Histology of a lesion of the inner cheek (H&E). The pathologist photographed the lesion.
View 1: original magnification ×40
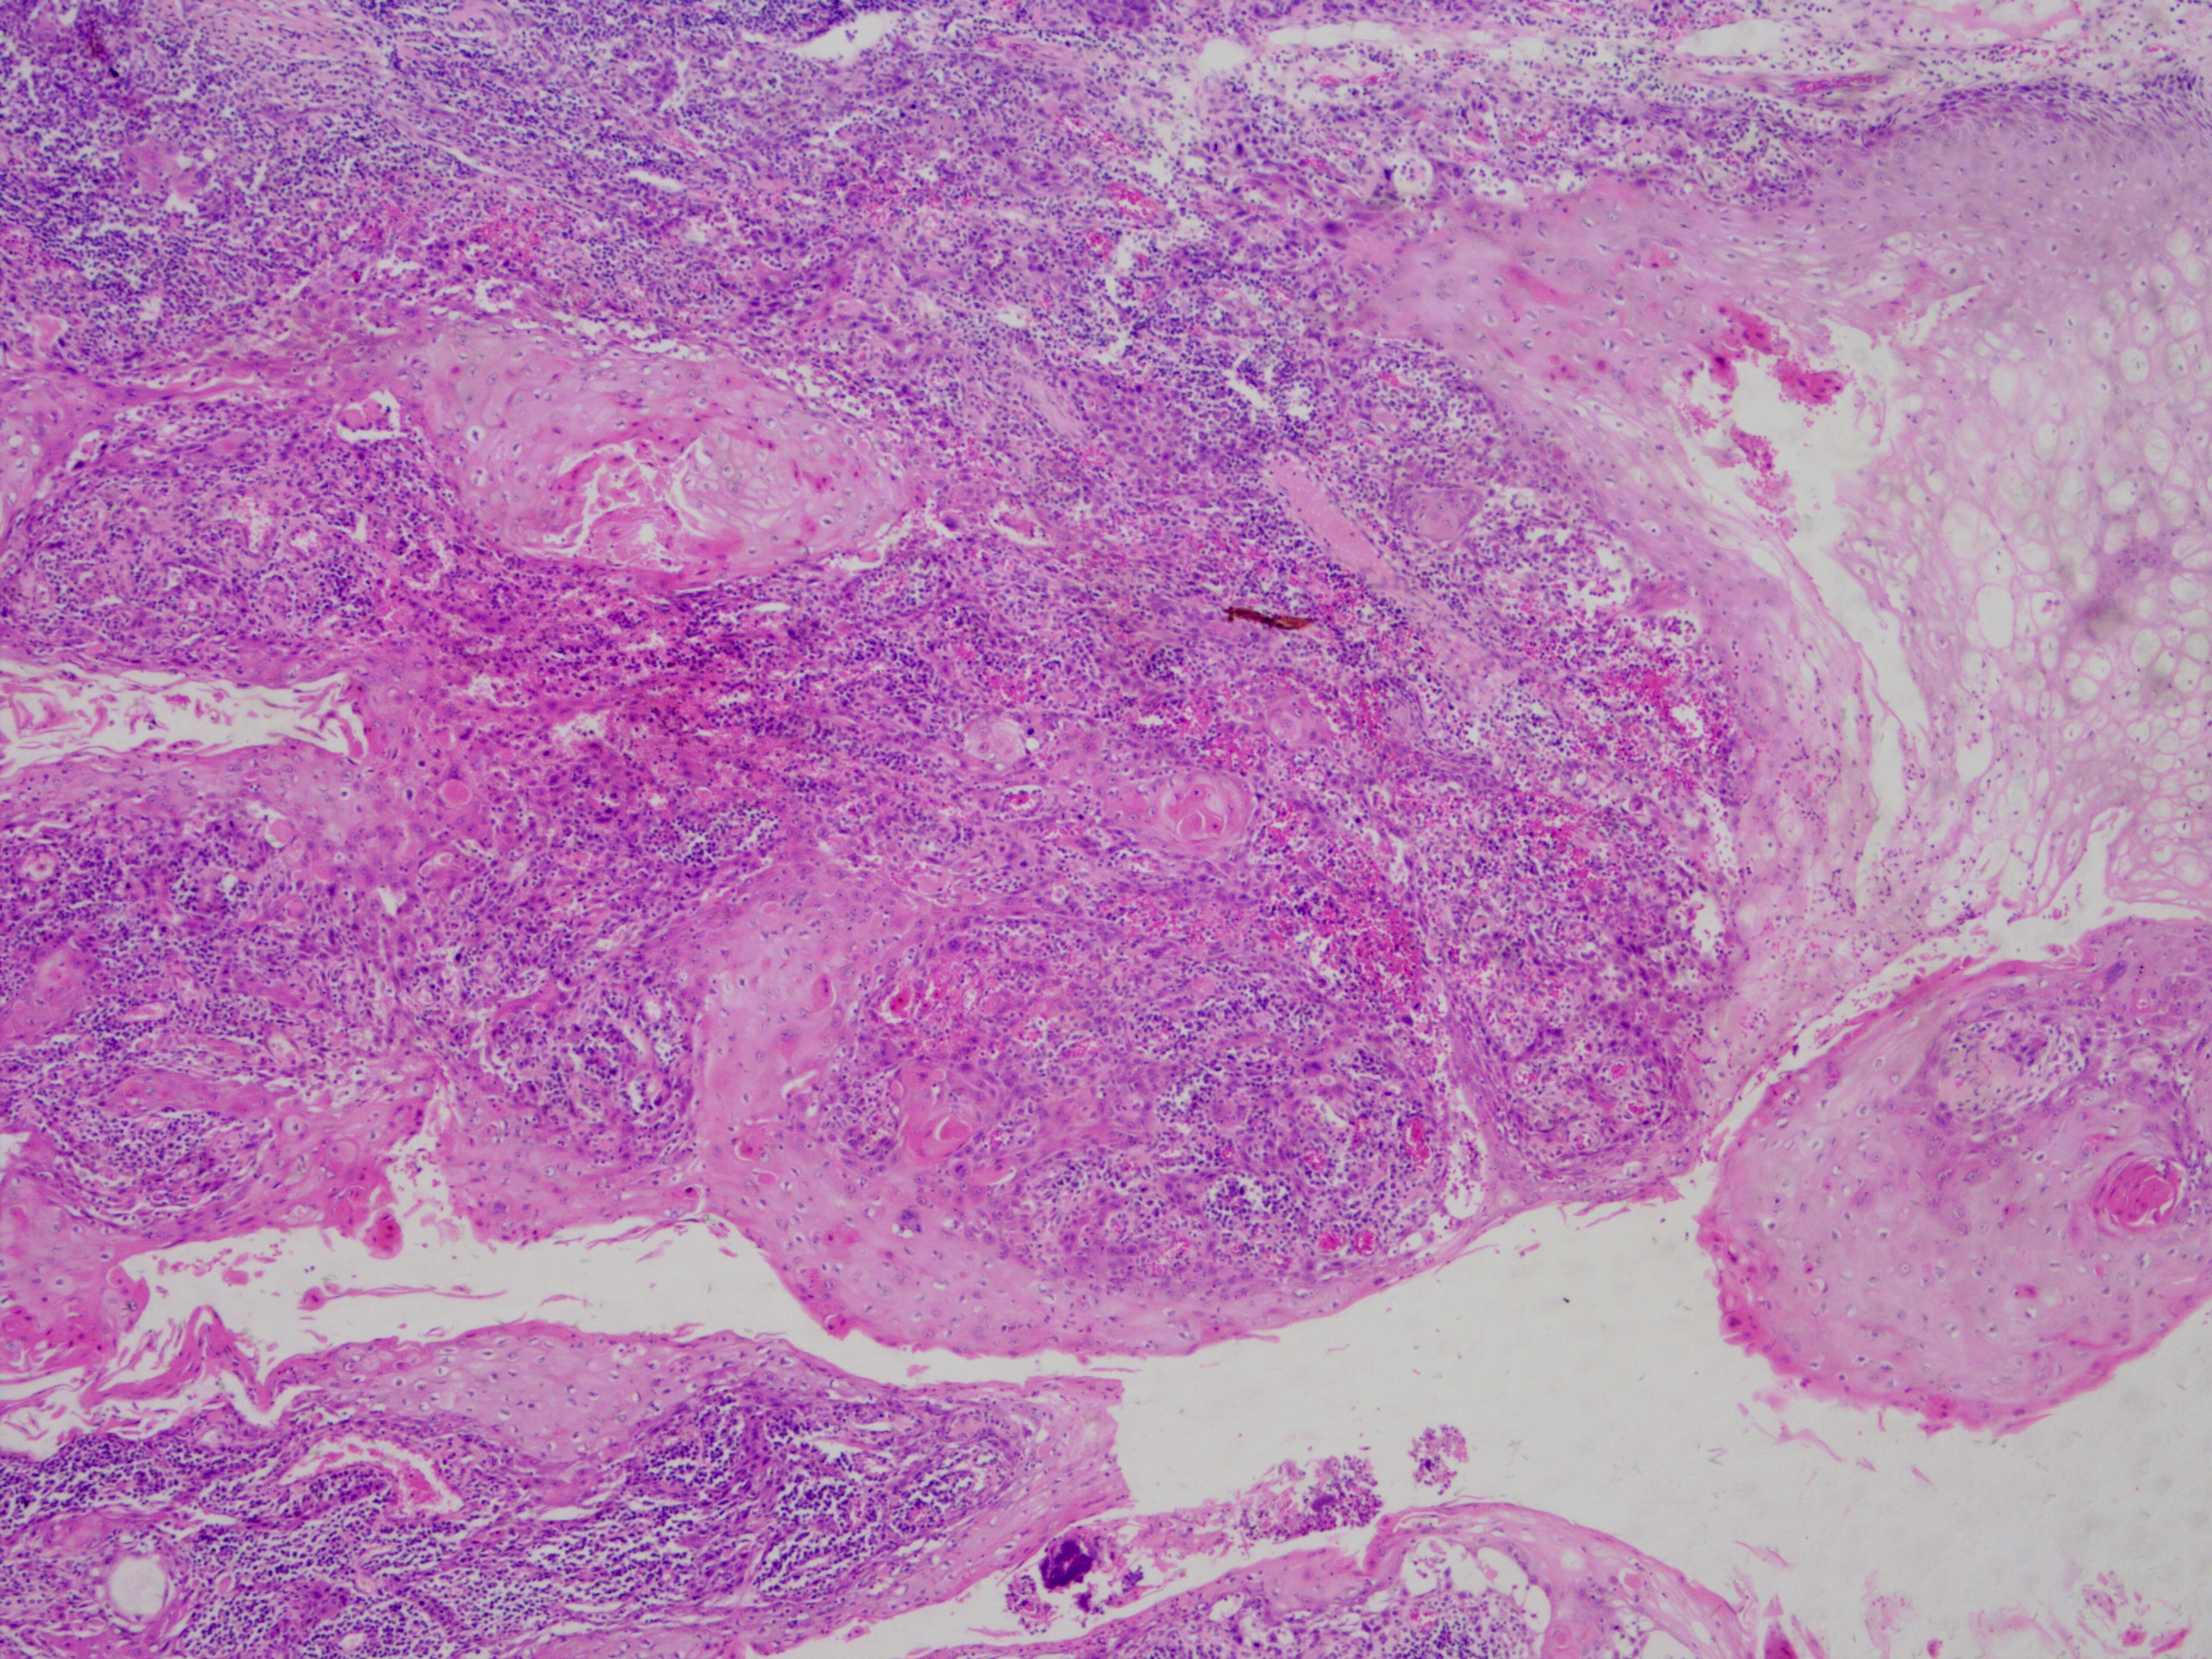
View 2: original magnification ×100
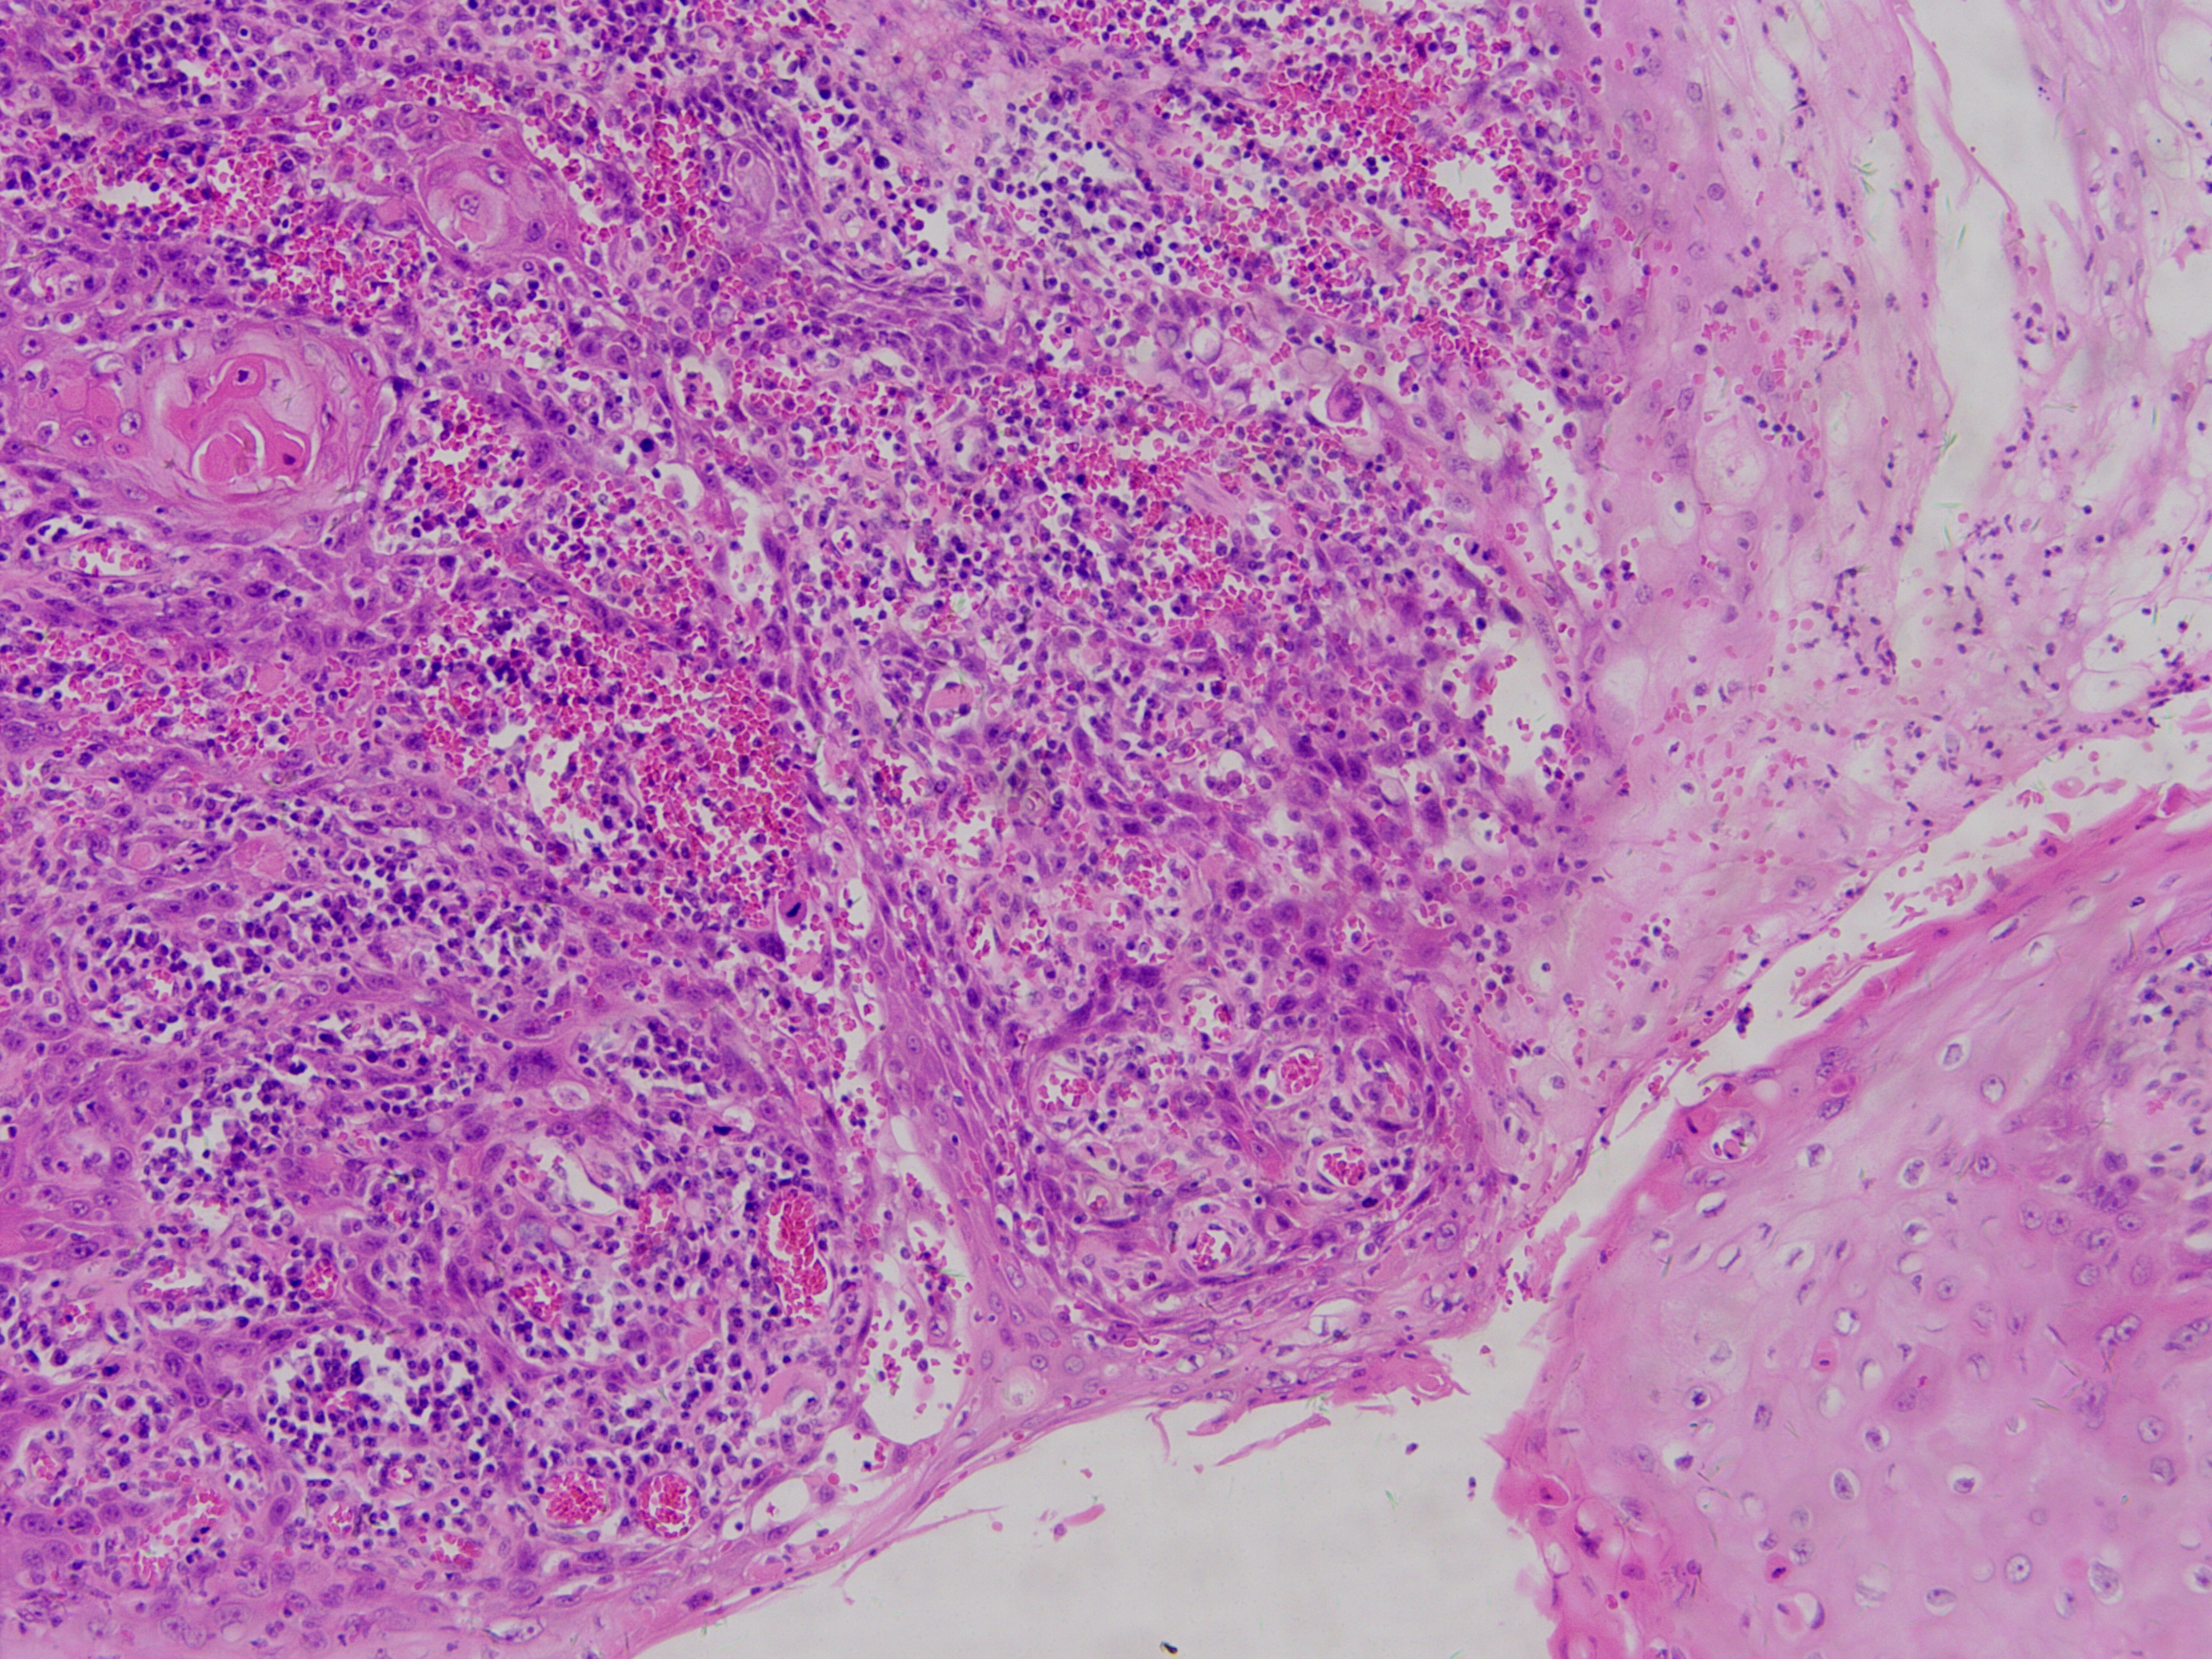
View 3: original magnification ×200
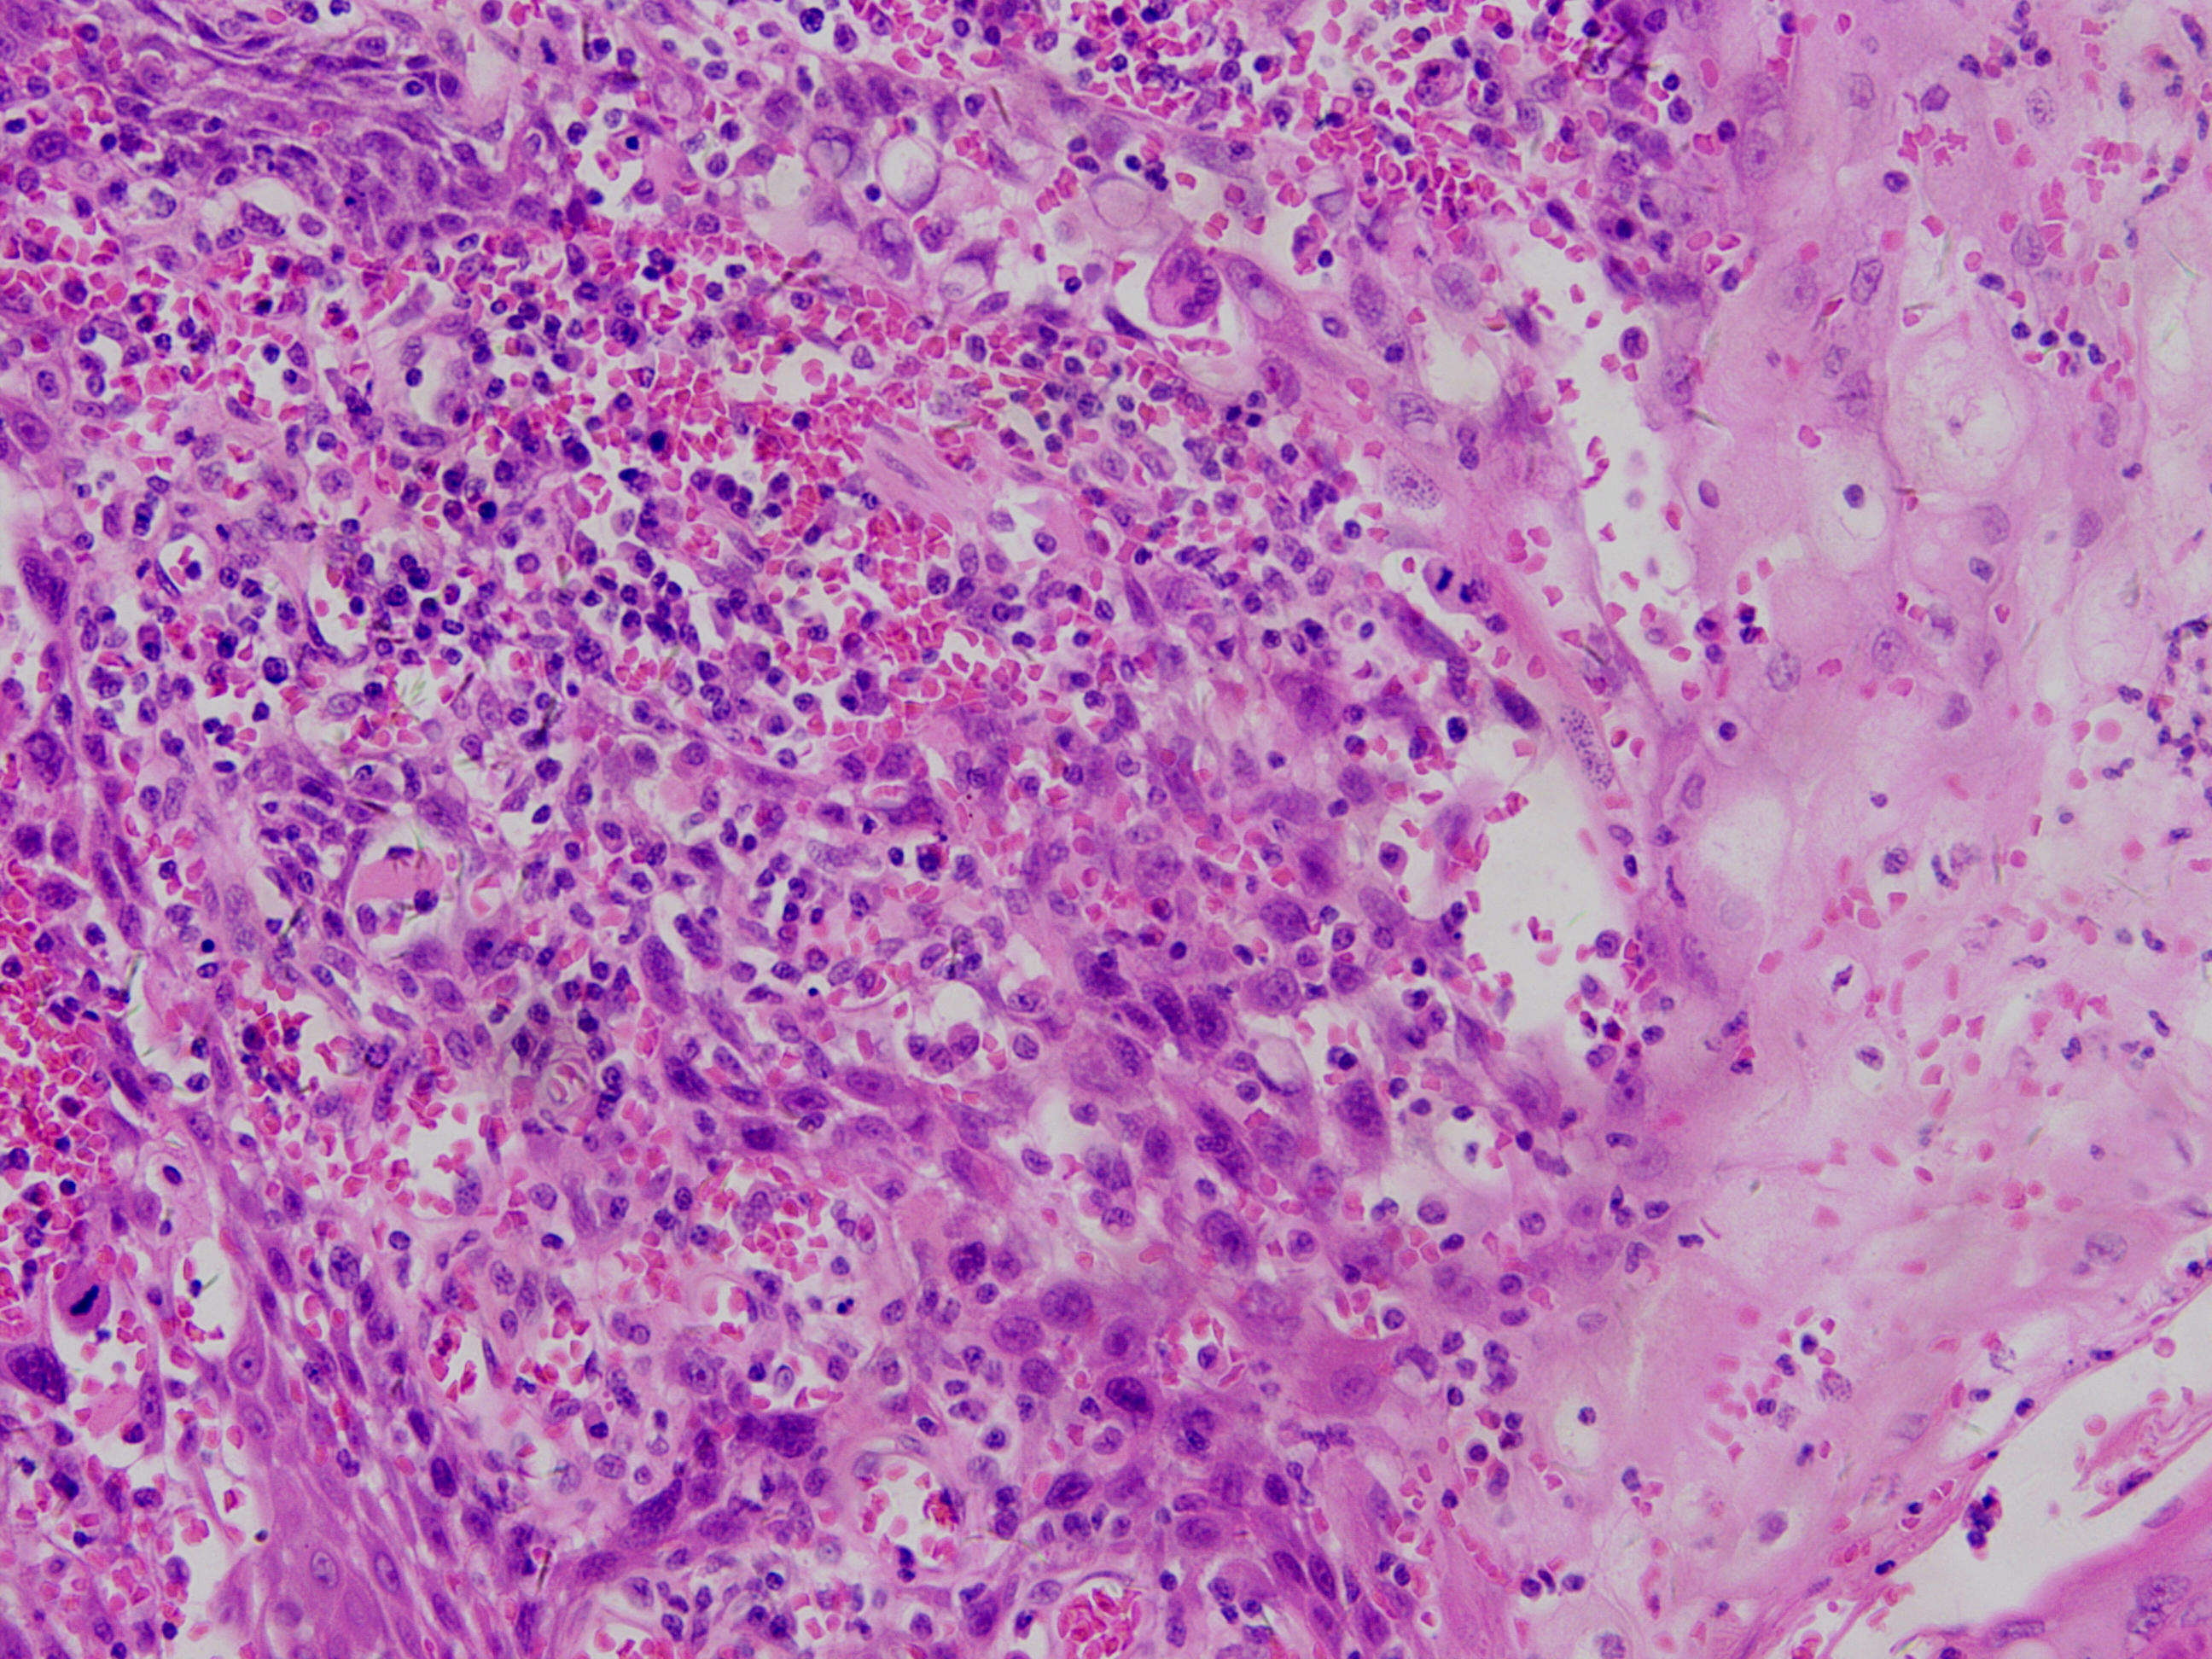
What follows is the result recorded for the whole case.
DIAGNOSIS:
Squamous cell carcinoma, moderately differentiated.